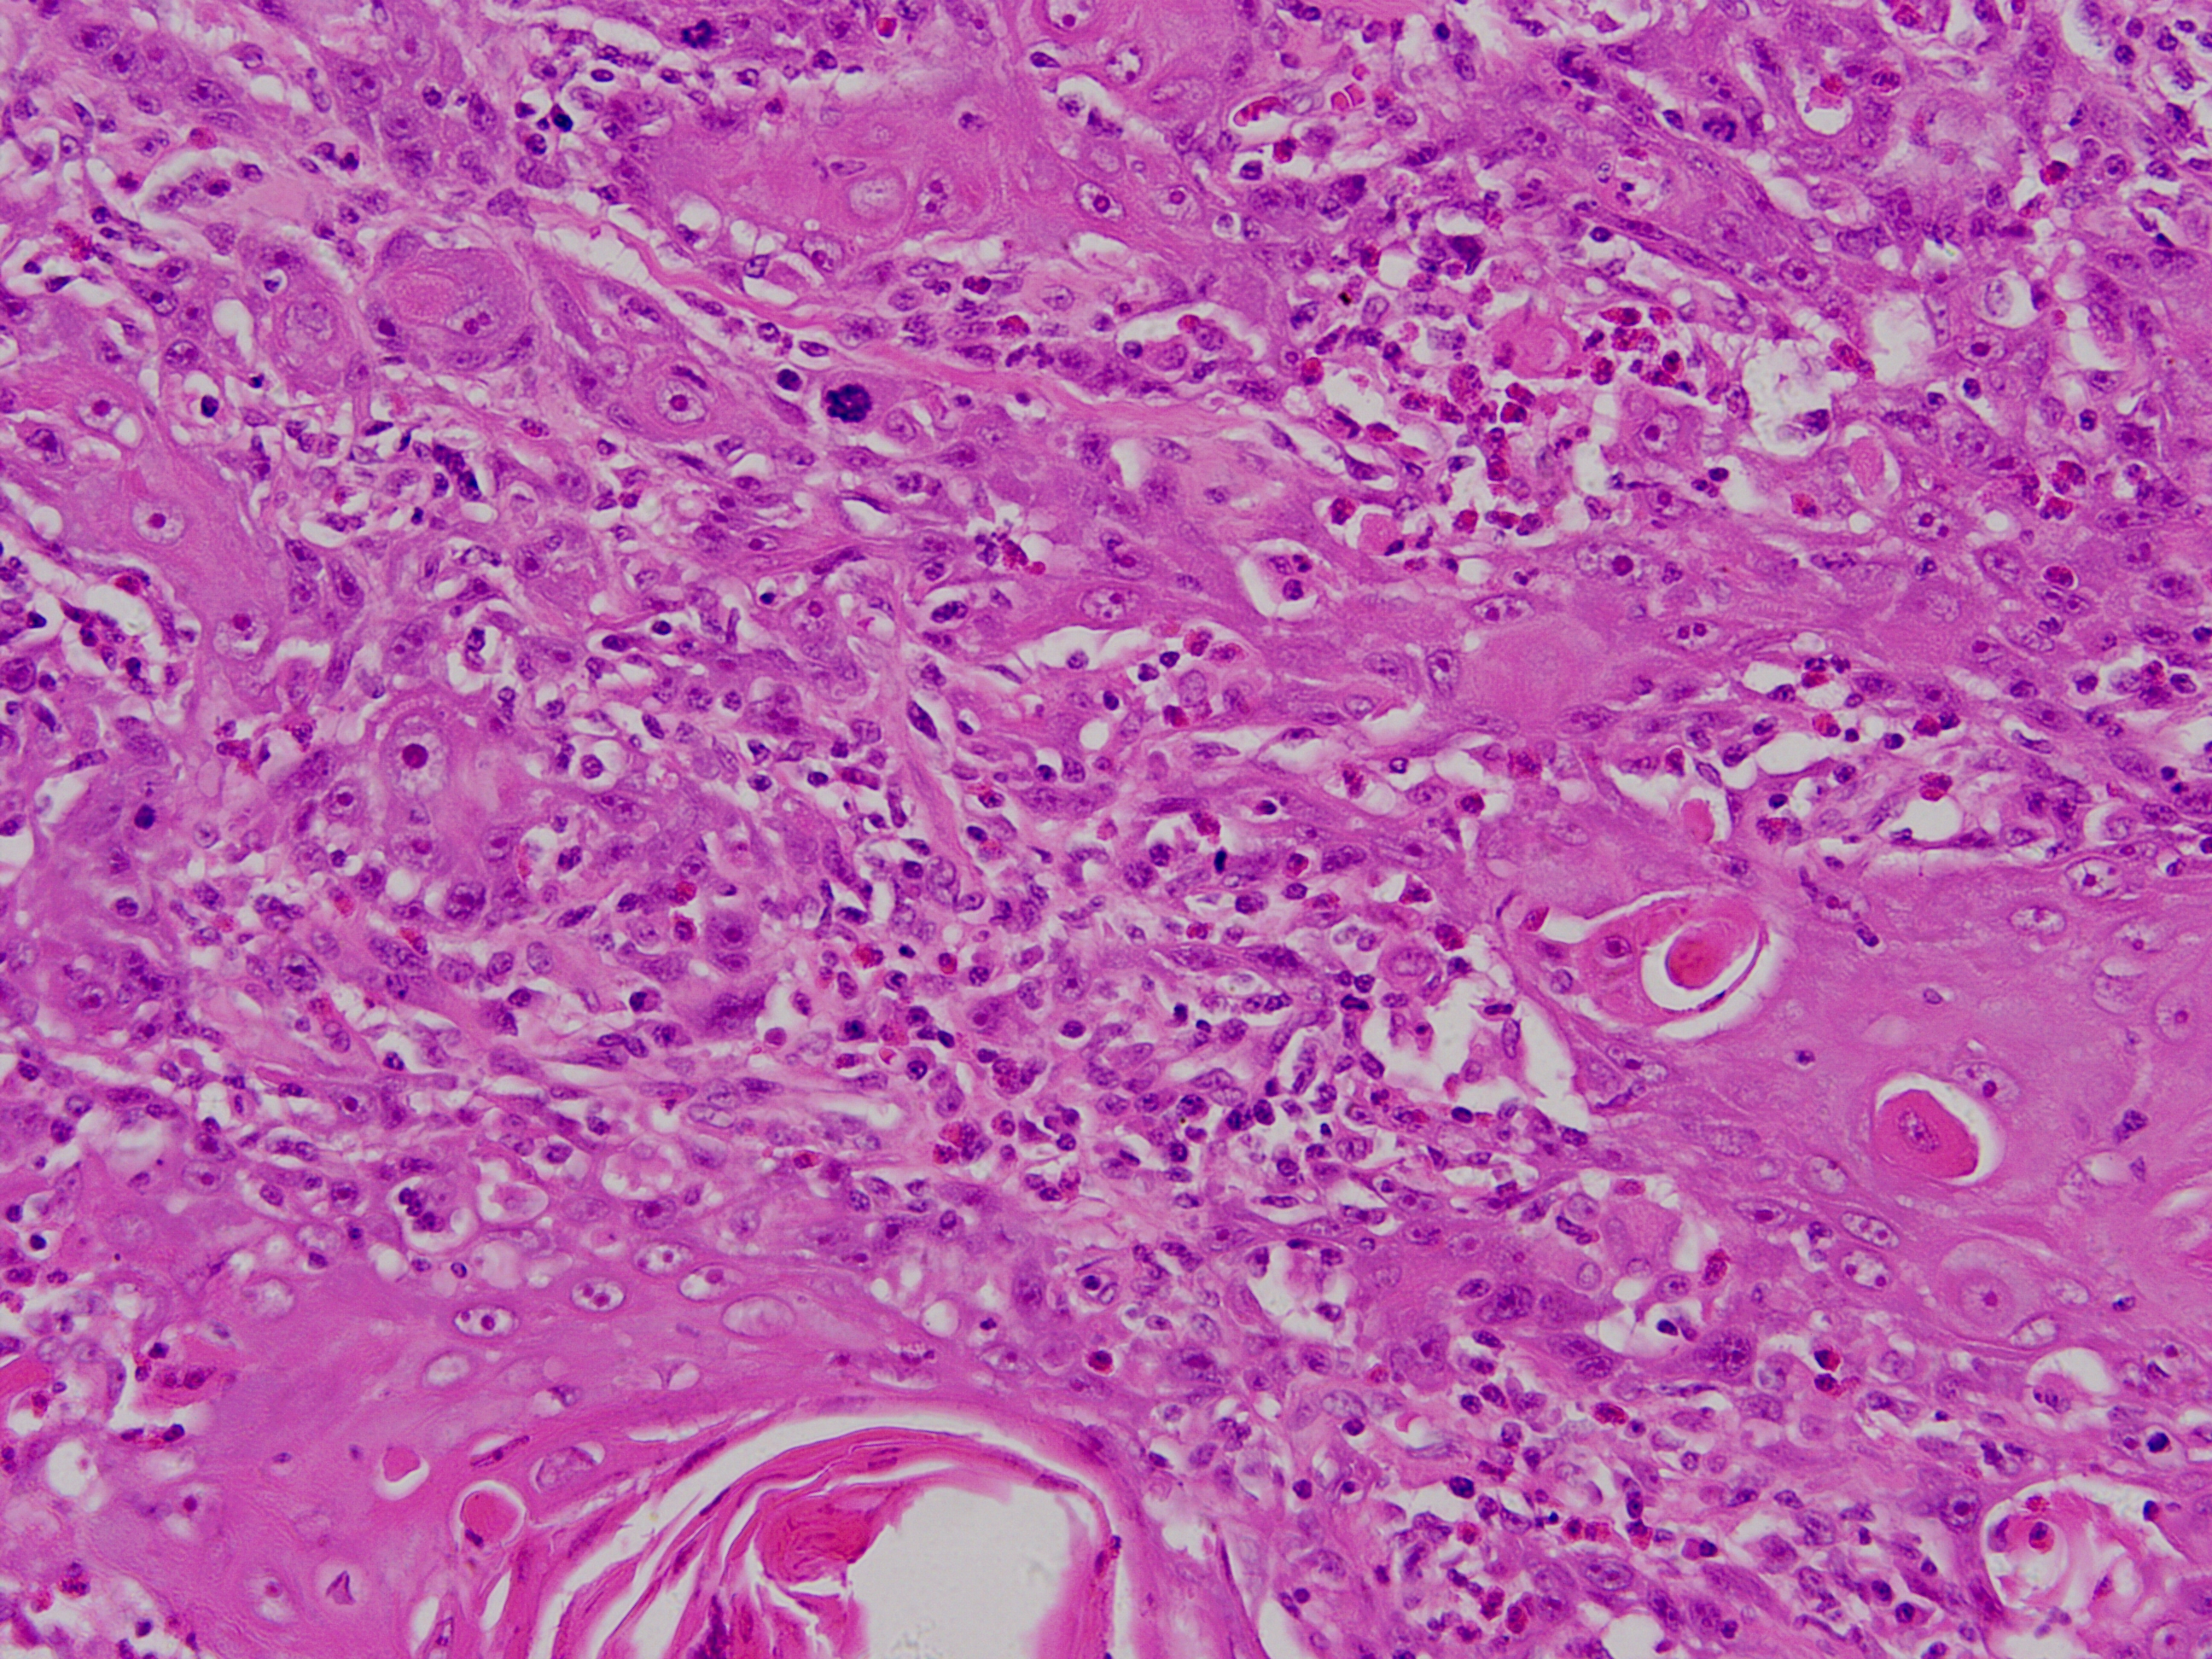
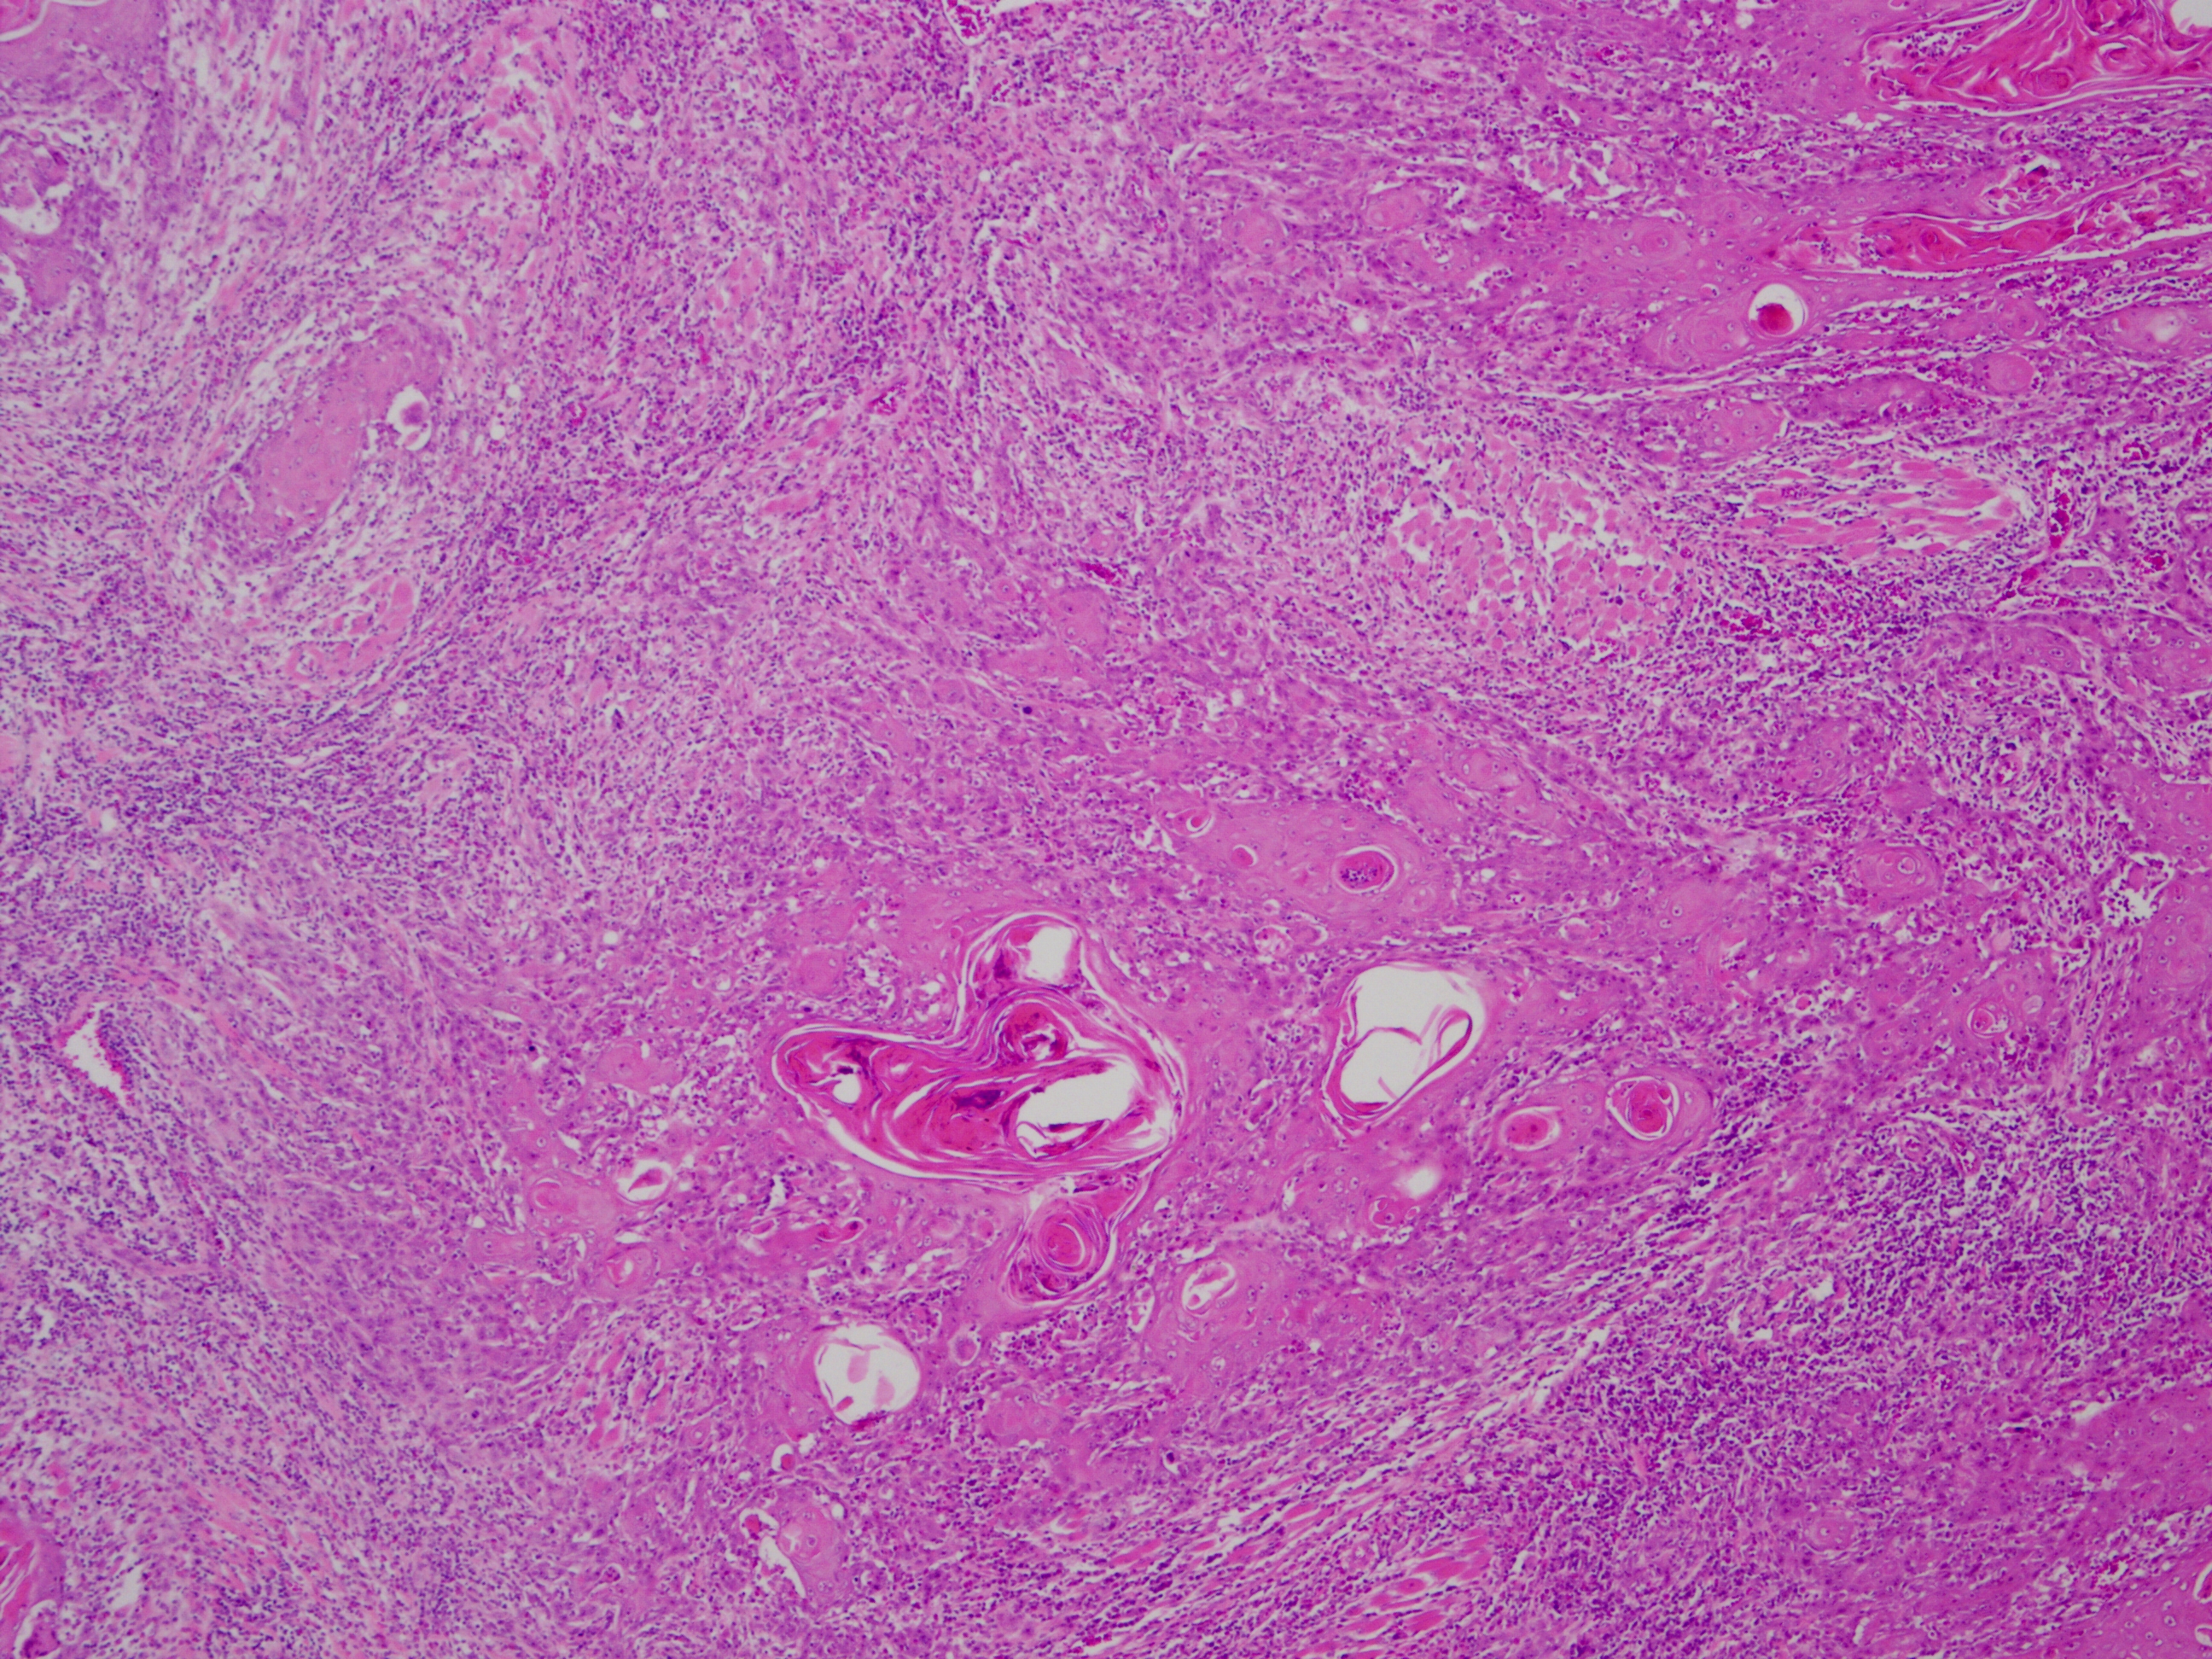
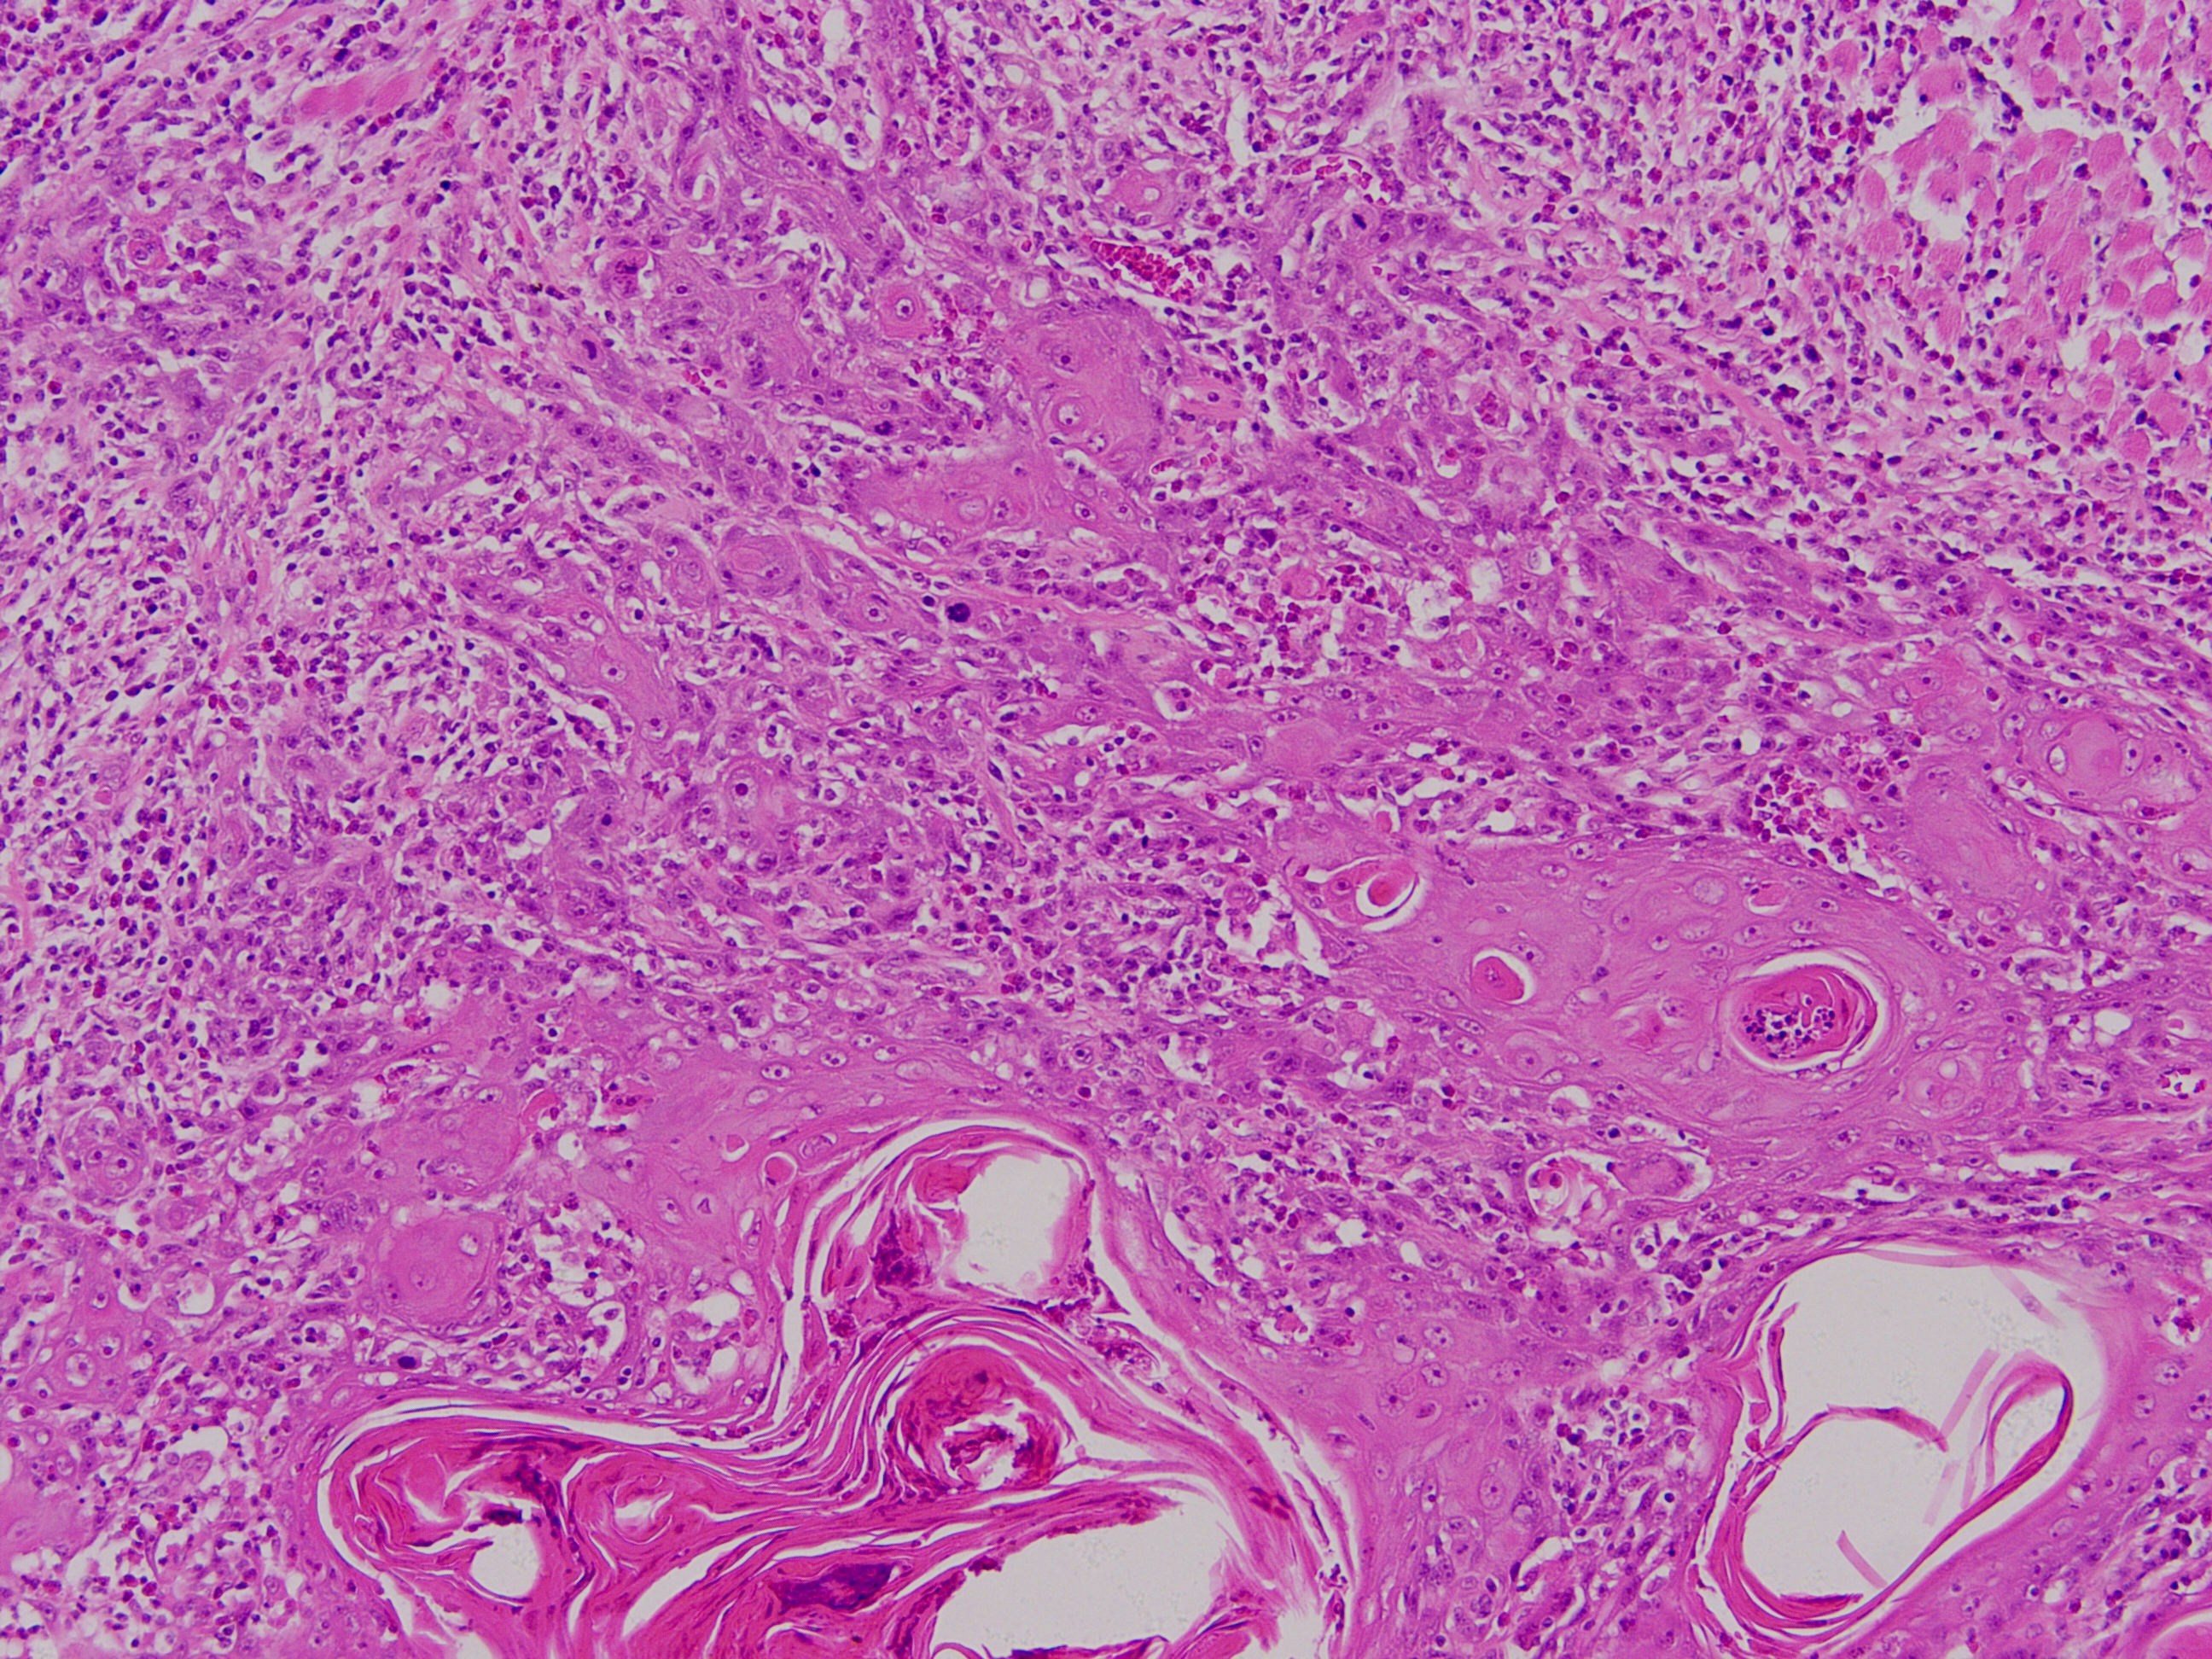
H&E section from the tongue showing the center of the lesion using 20x, 4x and 10x objectives, in that order.
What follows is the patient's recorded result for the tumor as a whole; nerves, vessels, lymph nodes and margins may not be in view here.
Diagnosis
Squamous cell carcinoma, moderately differentiated.
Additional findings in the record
Recorded findings include perineural invasion (PNI) and metastasis to head and neck lymph nodes. No evidence of intravascular tumor emboli is recorded. The surgical margin was recorded as negative.